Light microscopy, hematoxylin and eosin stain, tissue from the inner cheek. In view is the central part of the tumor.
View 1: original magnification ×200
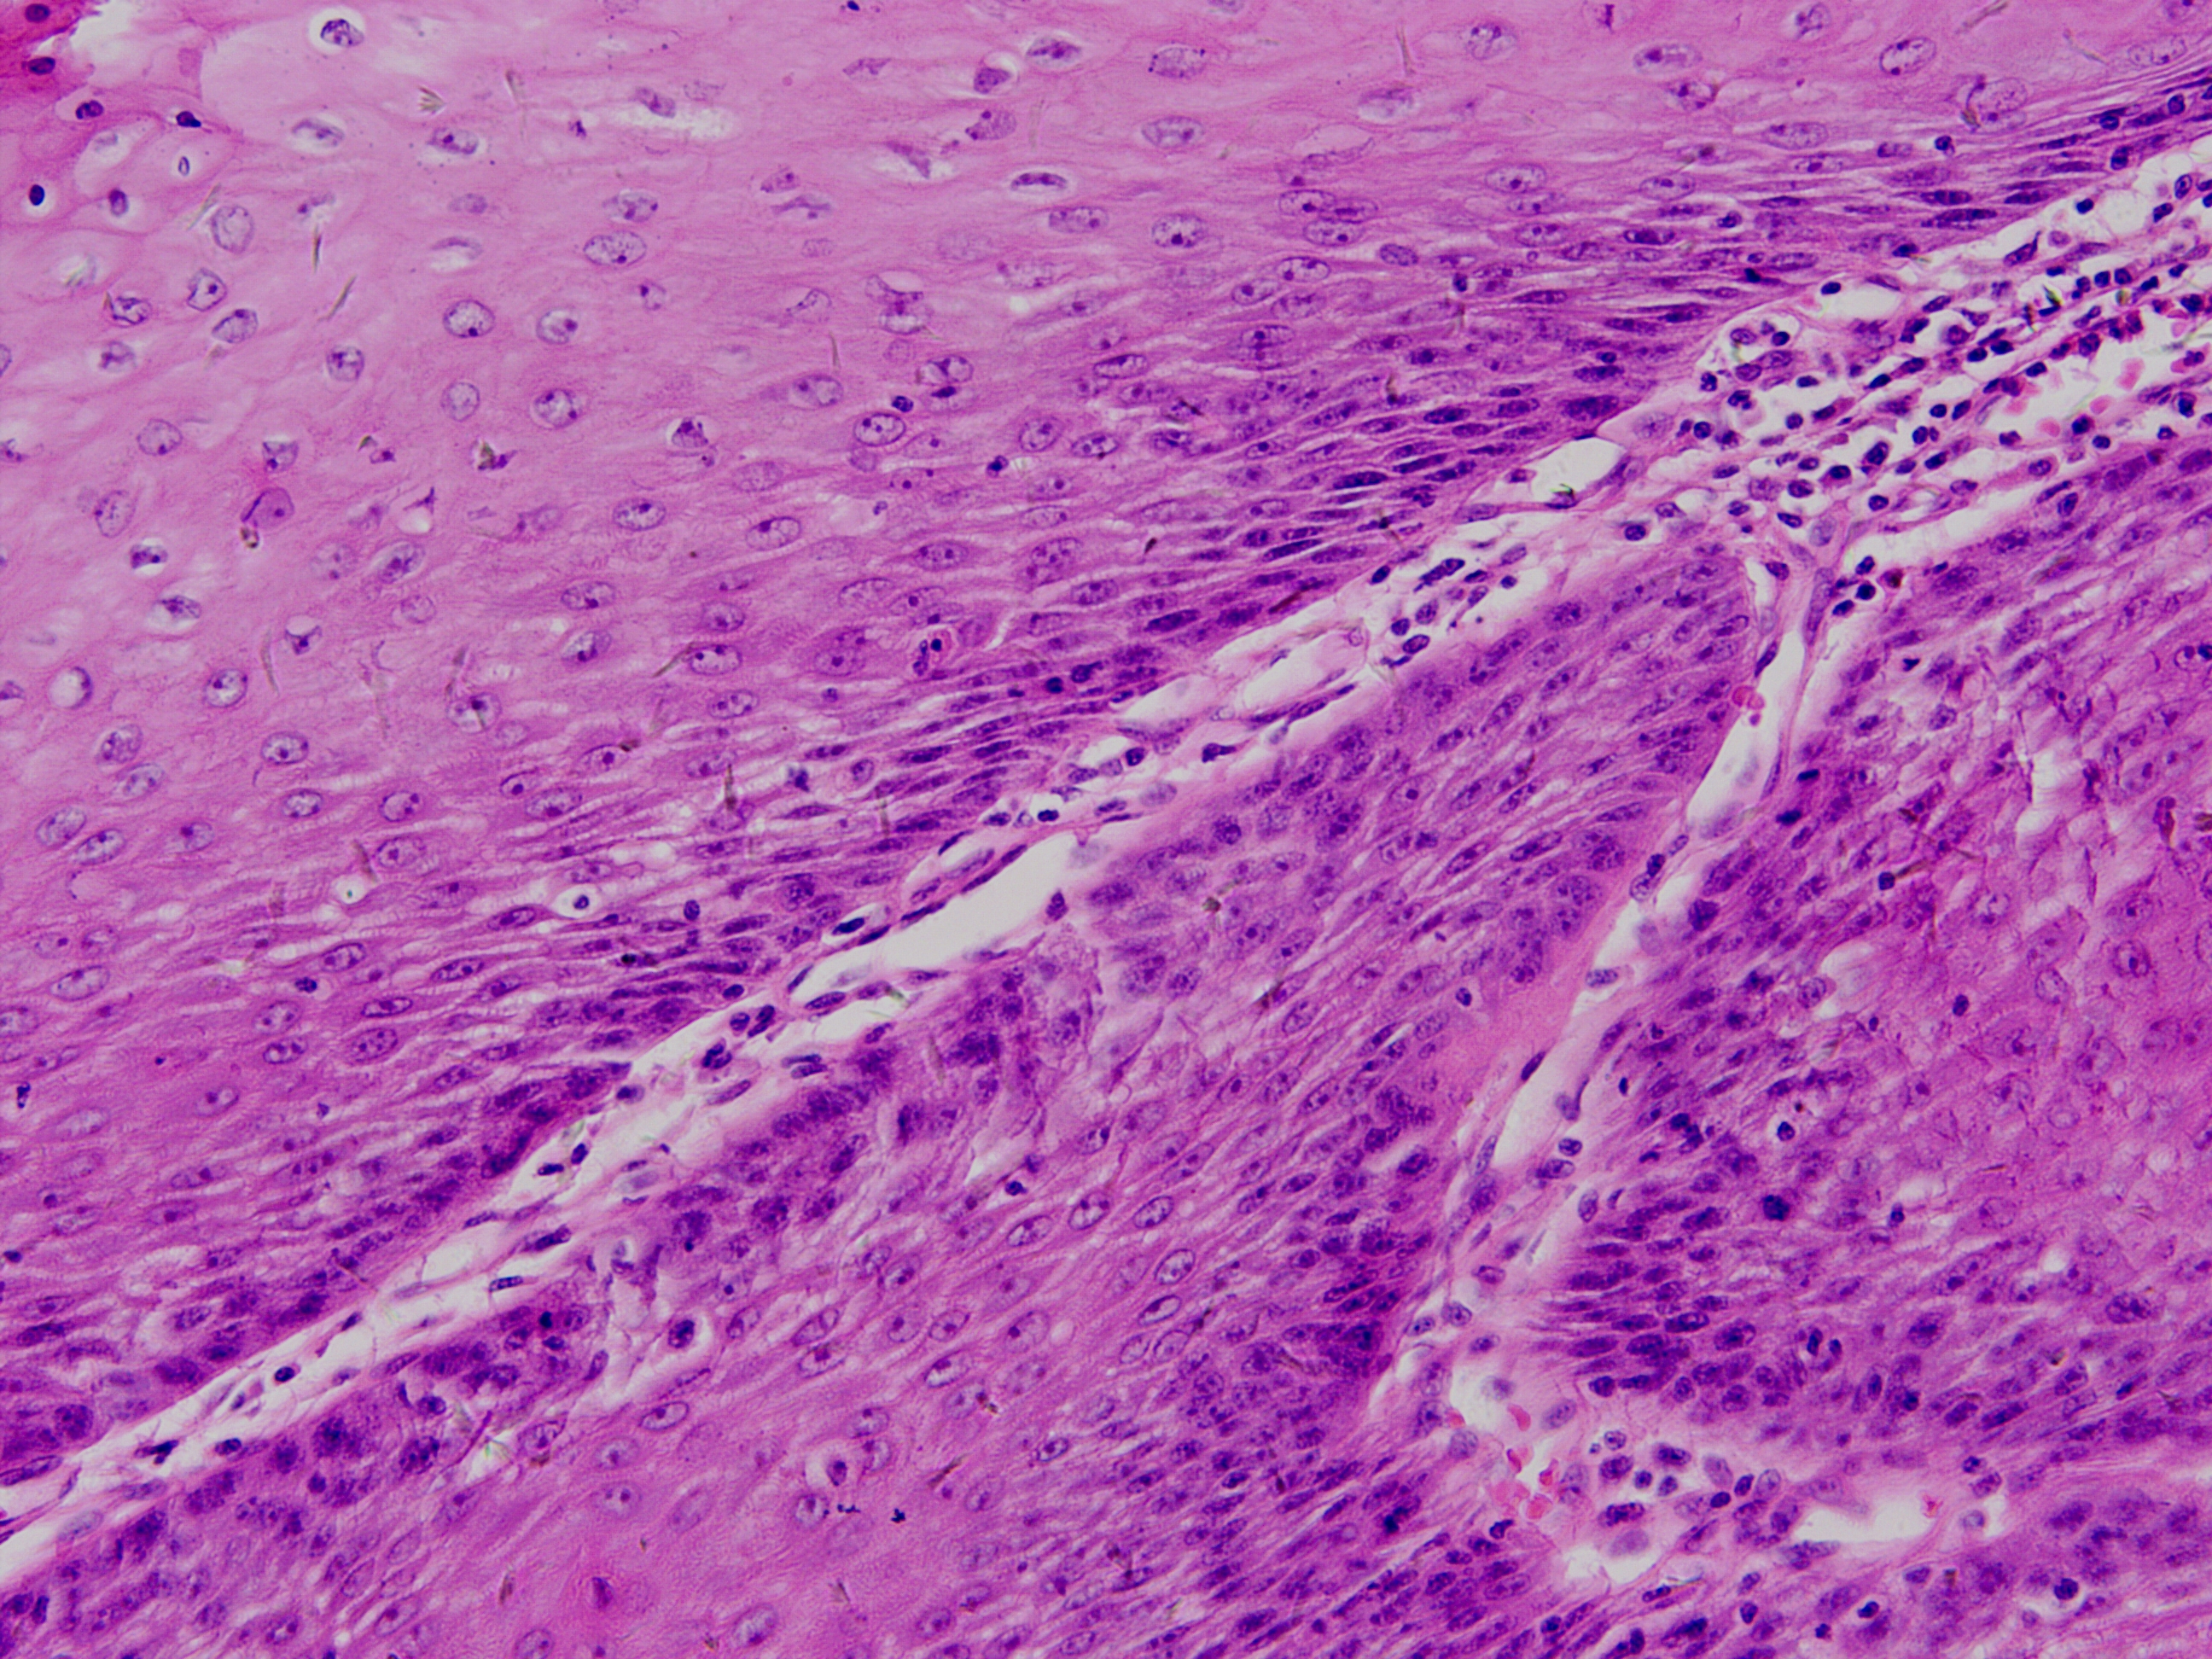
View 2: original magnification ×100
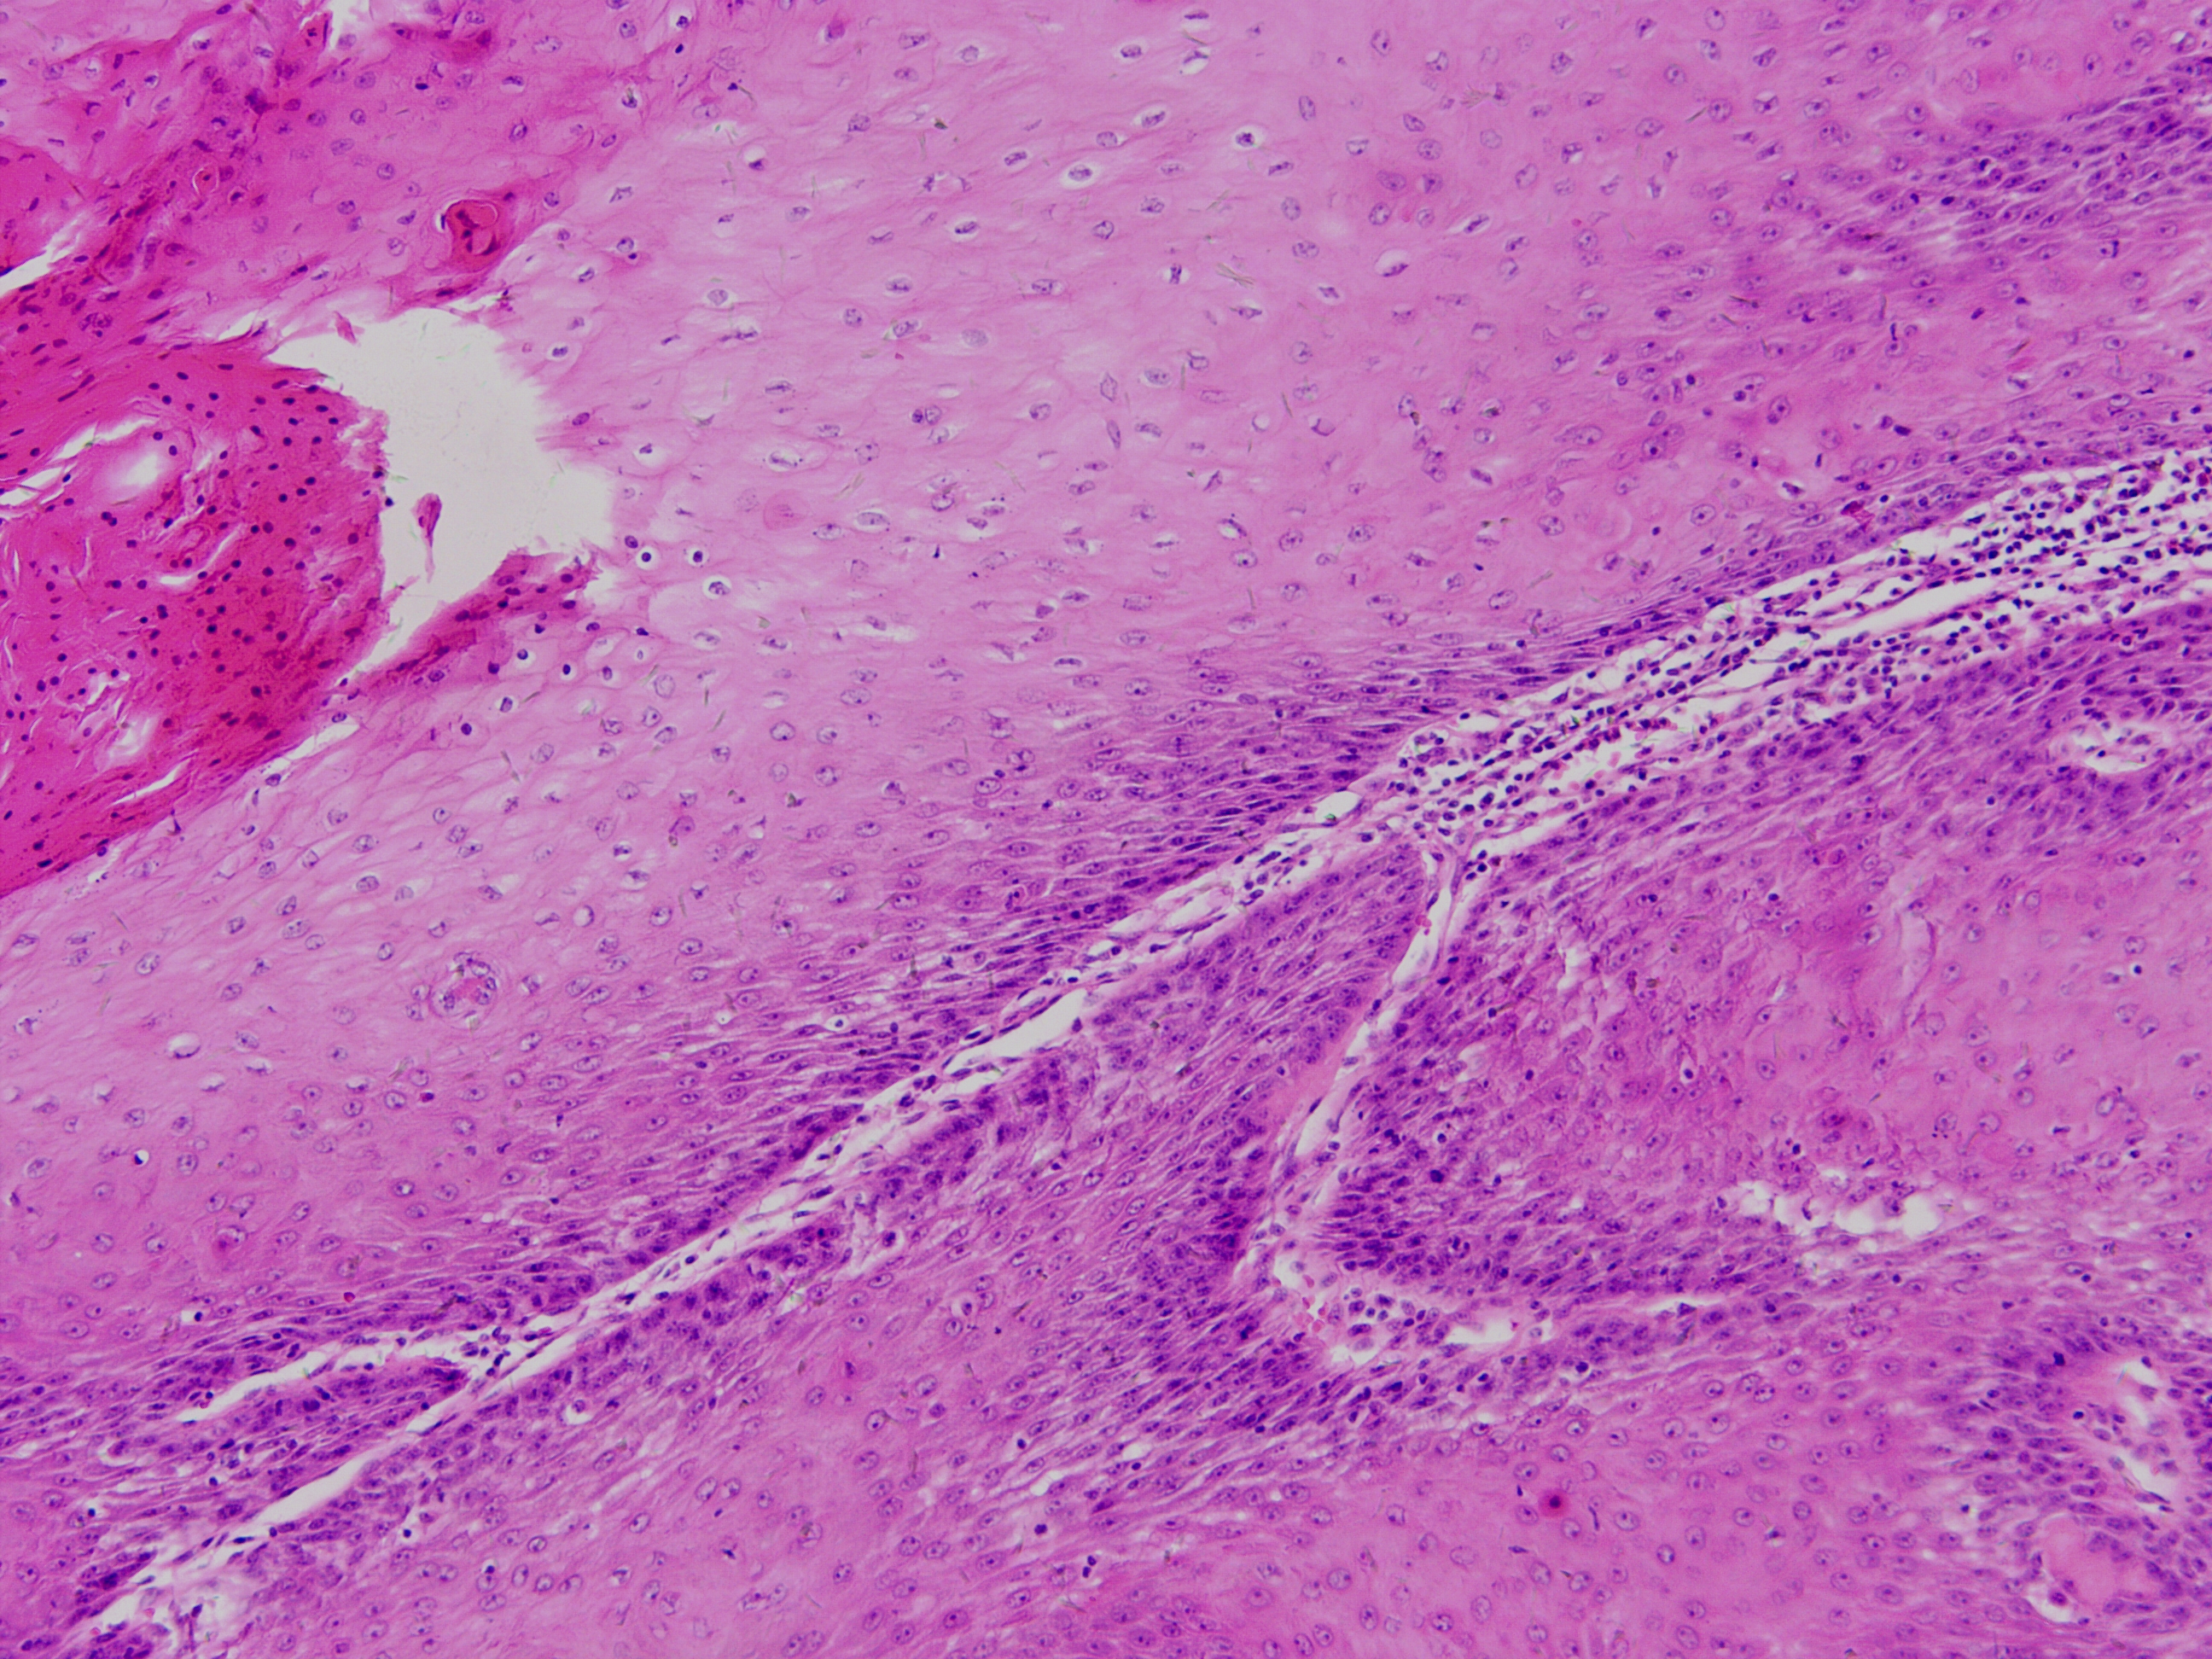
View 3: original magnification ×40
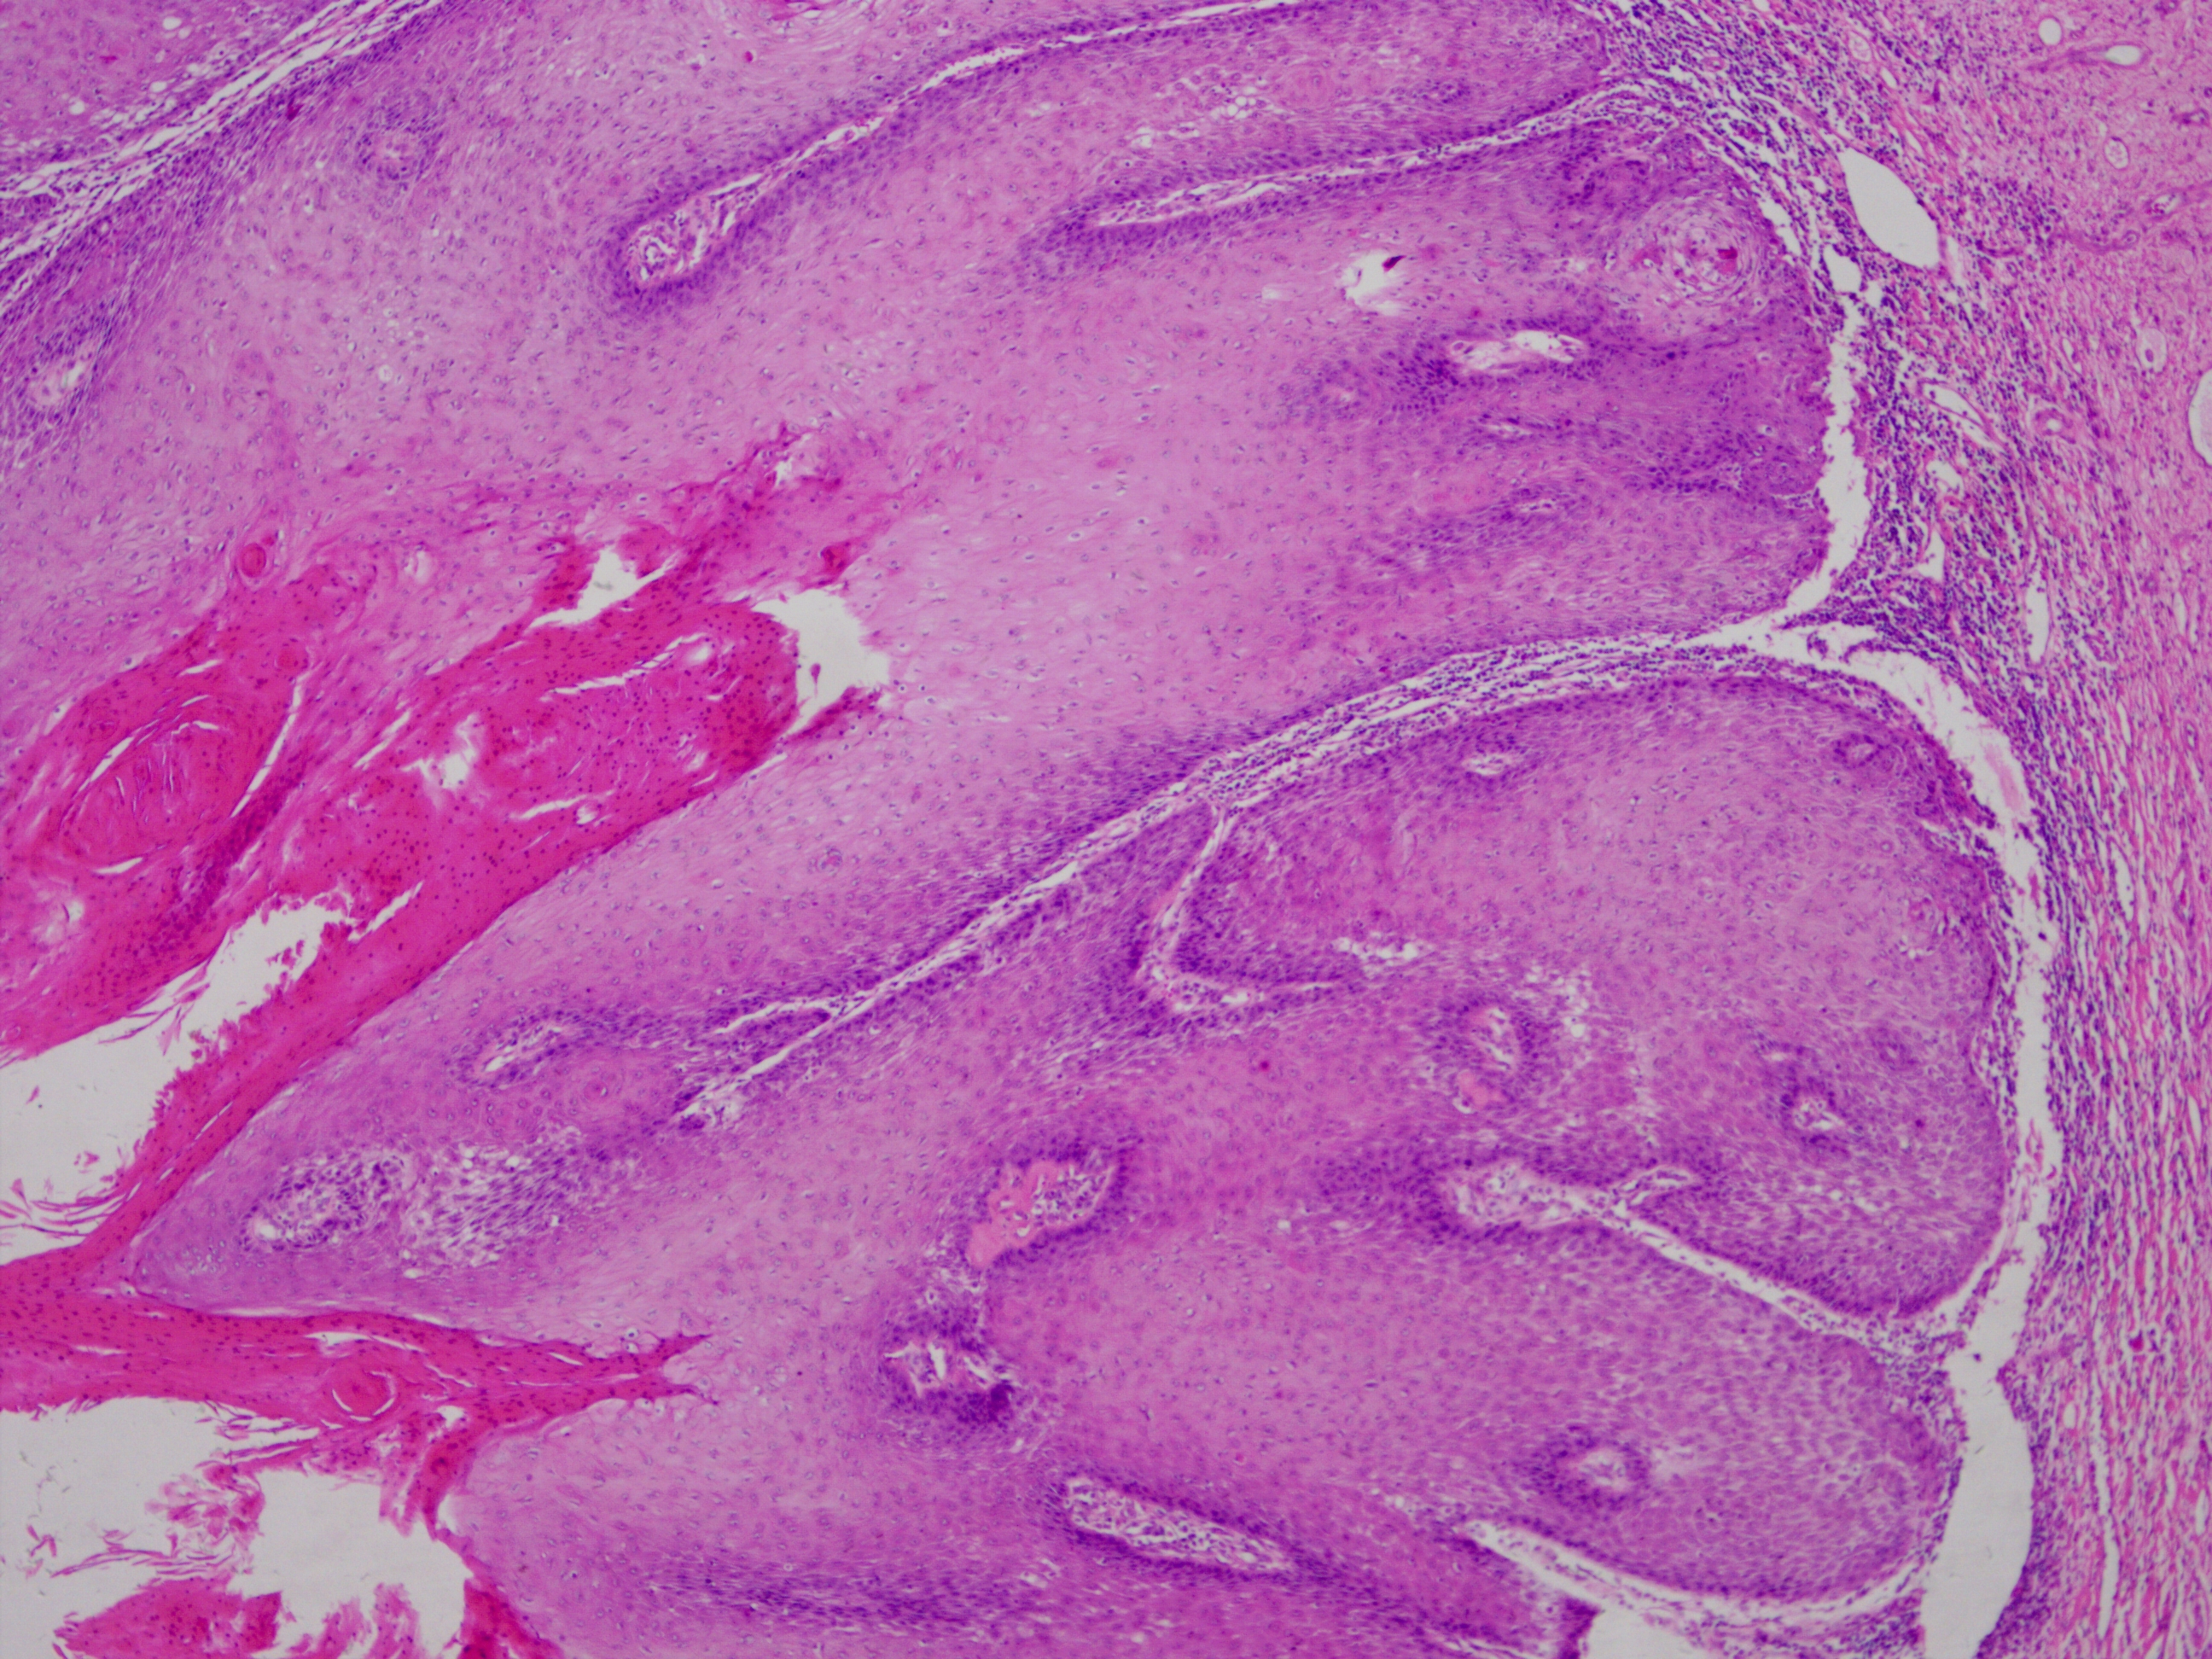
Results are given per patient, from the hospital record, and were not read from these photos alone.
The diagnosis is well differentiated squamous cell carcinoma of the inner cheek. The record shows no perineural invasion (PNI), vascular invasion or metastasis to head and neck lymph nodes. The surgical margin was clear of tumor.